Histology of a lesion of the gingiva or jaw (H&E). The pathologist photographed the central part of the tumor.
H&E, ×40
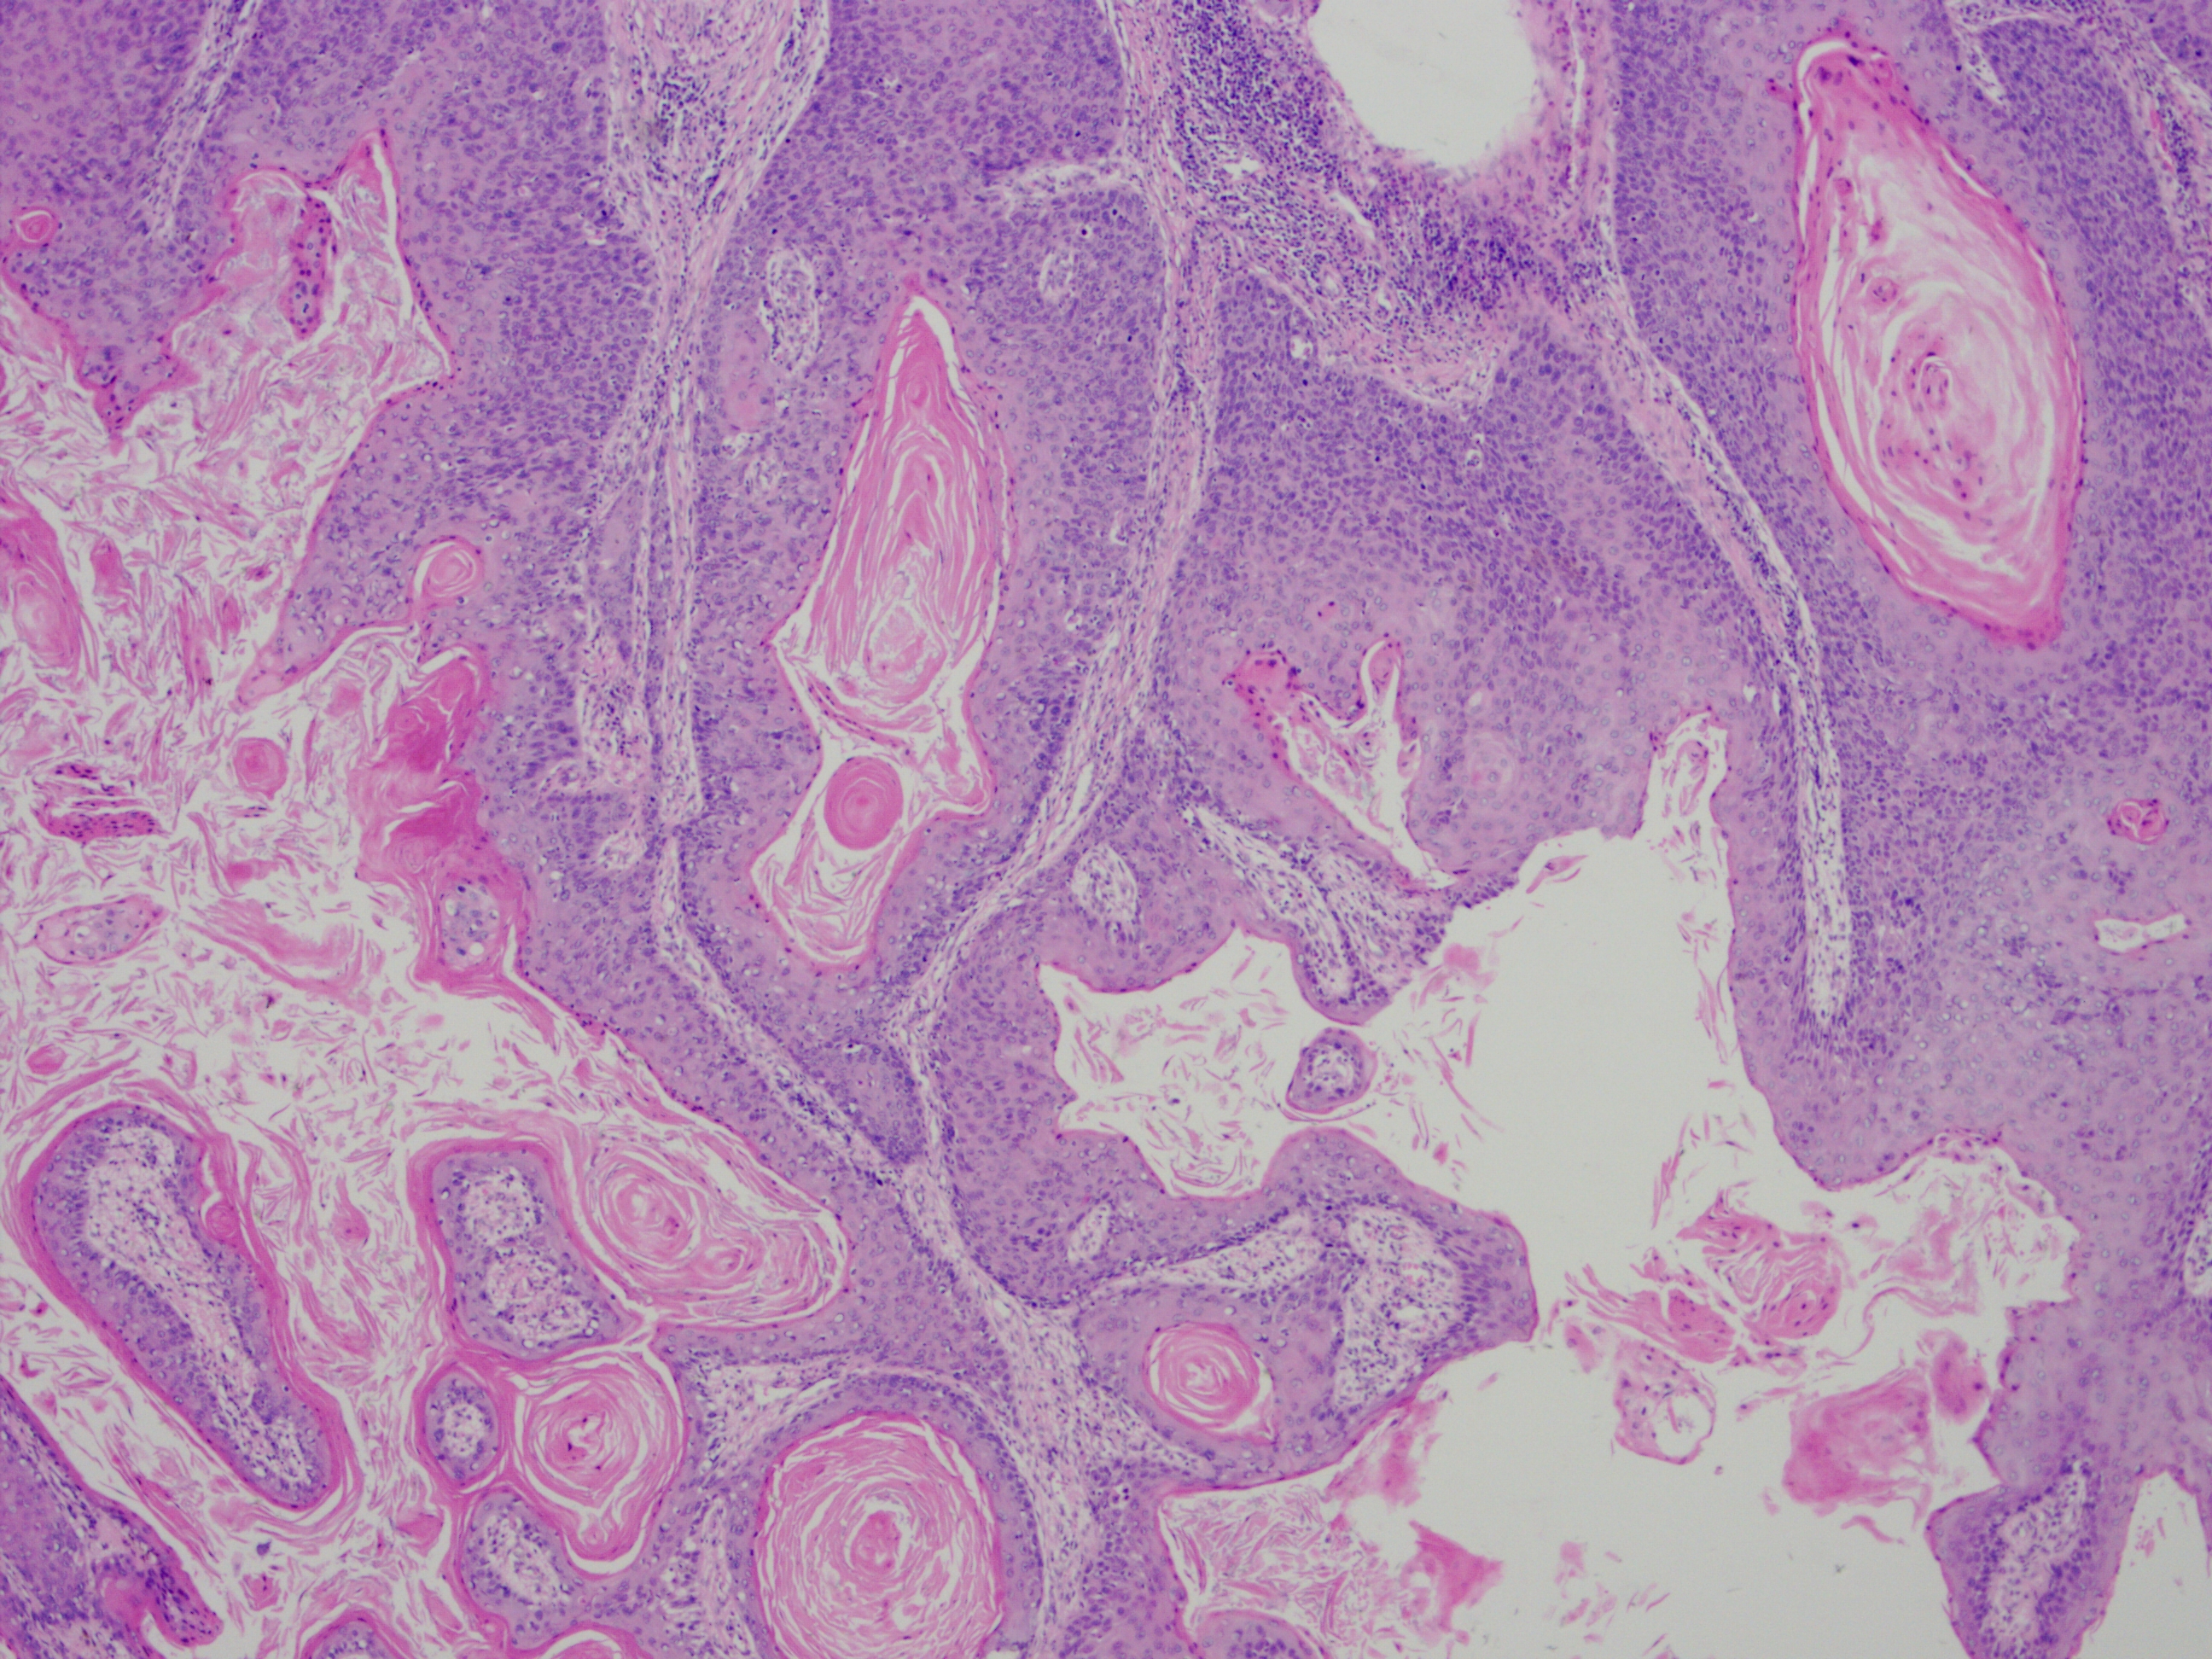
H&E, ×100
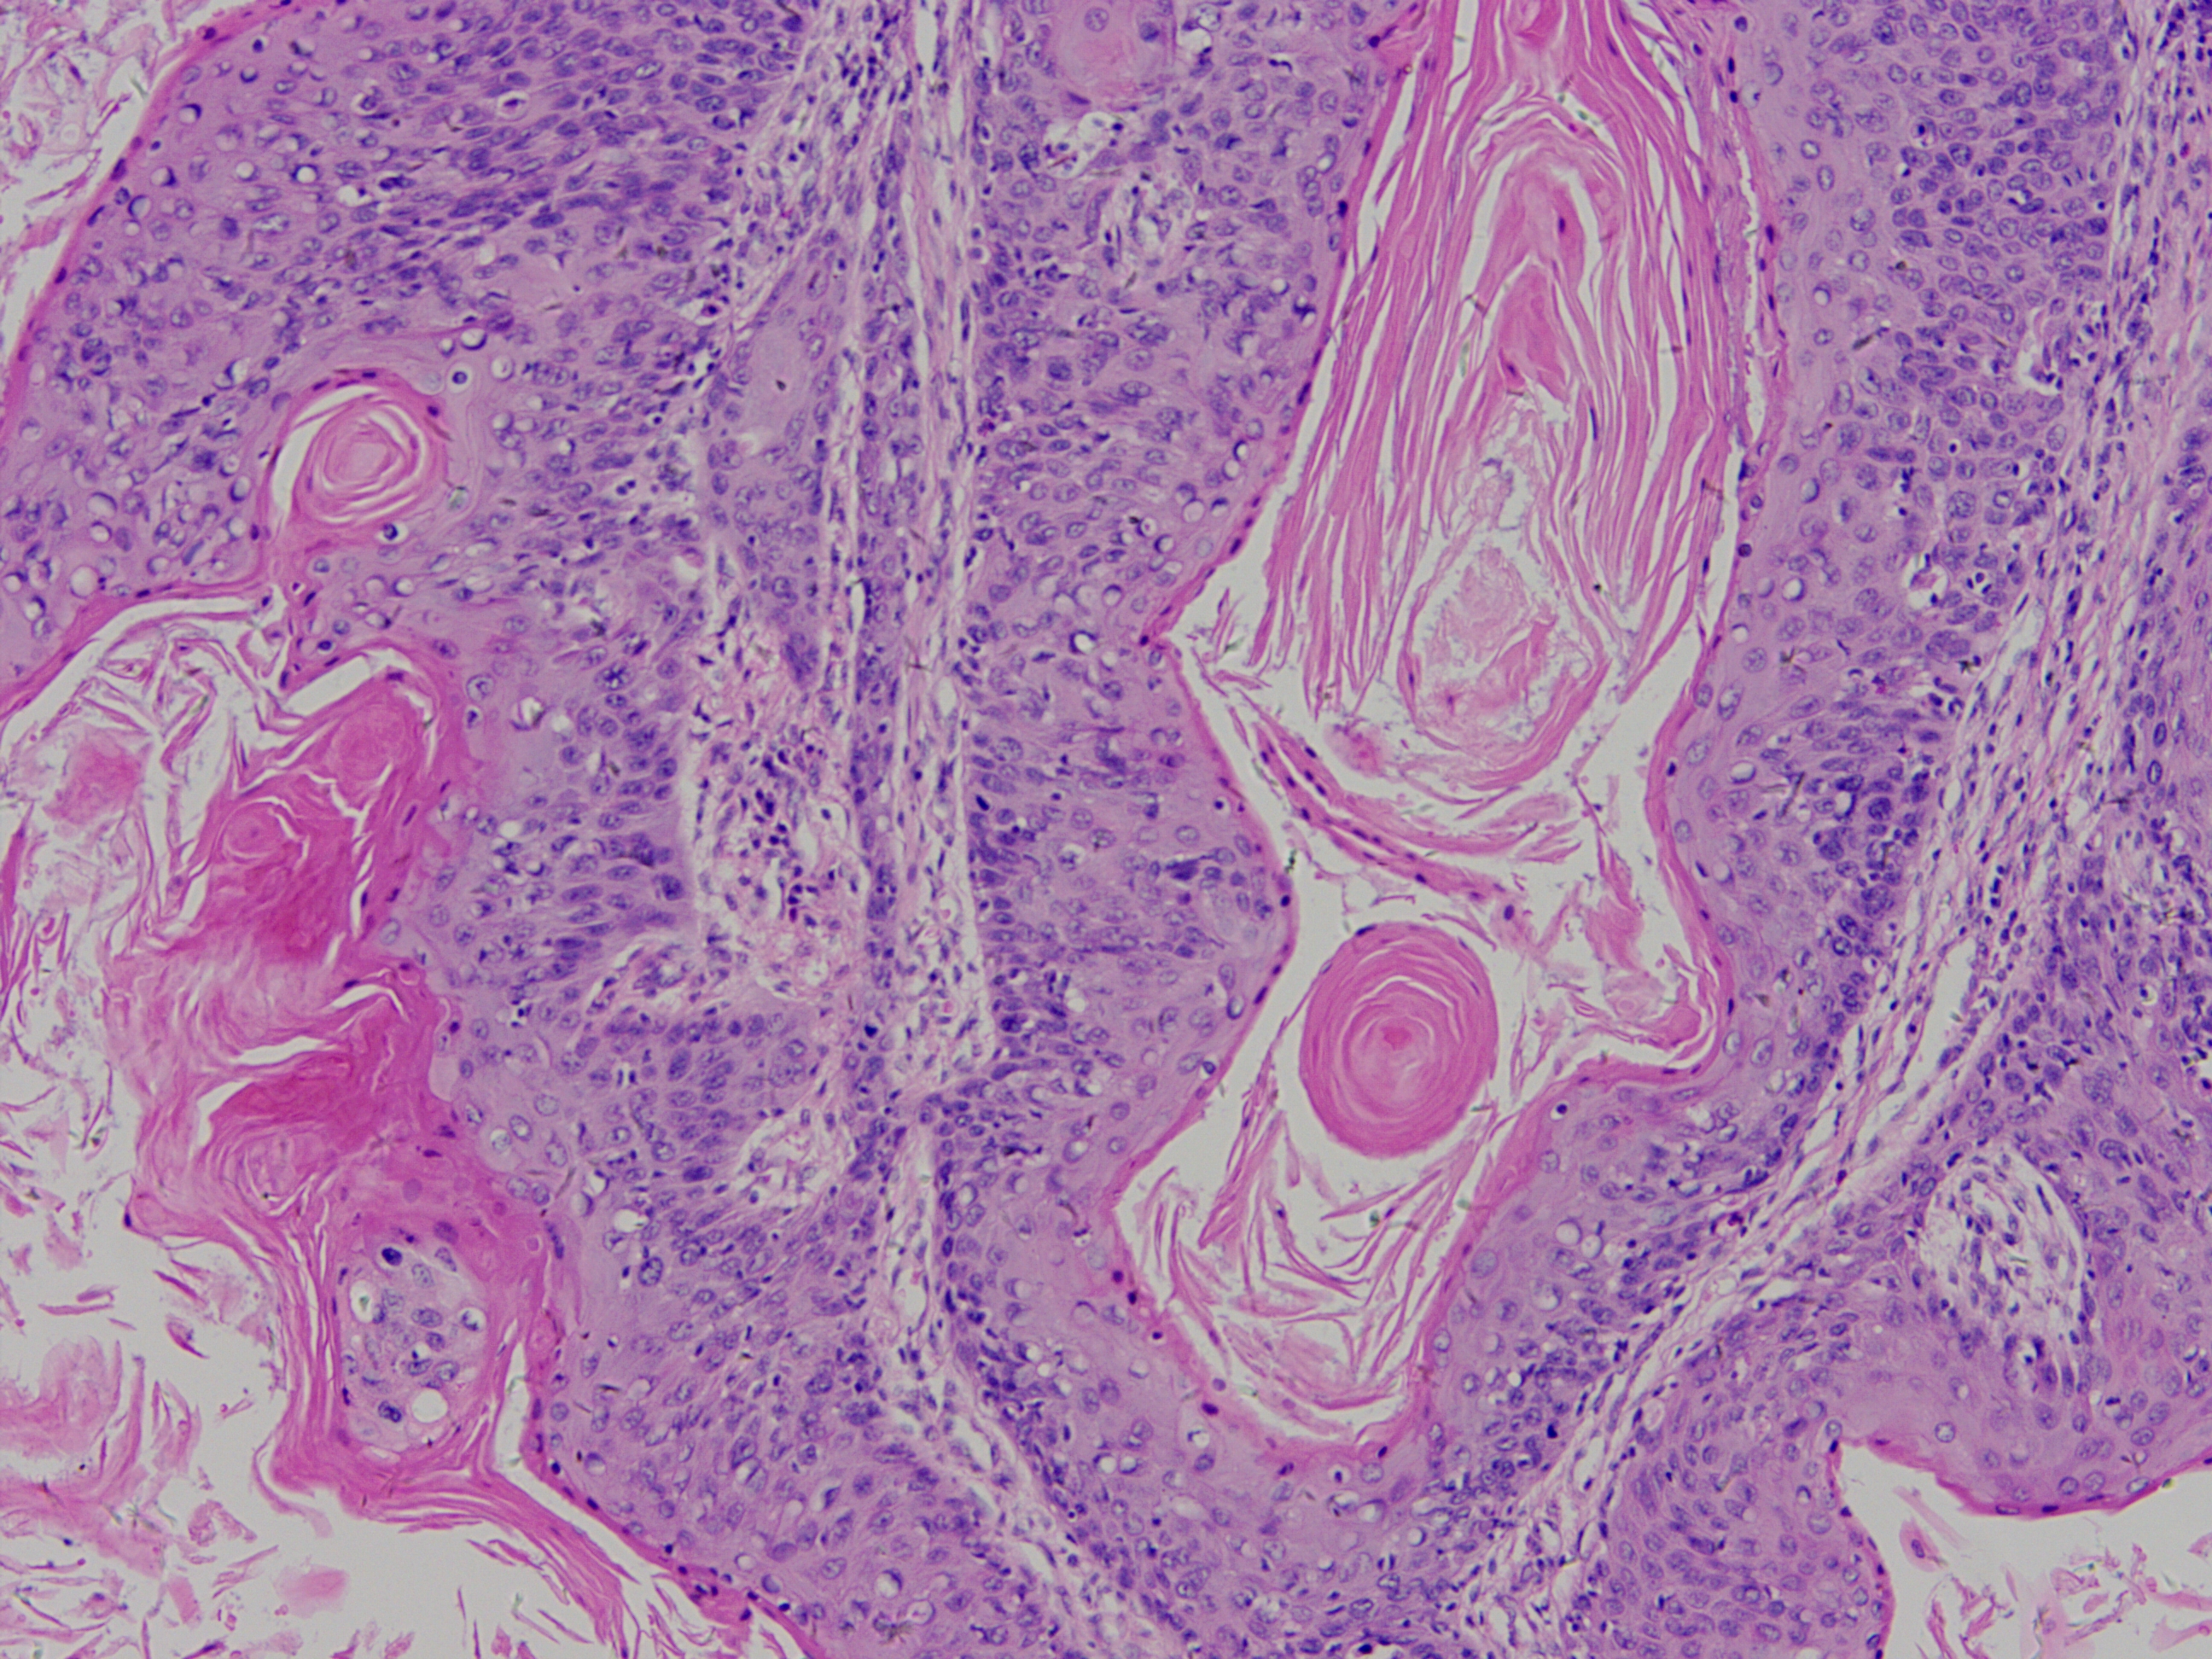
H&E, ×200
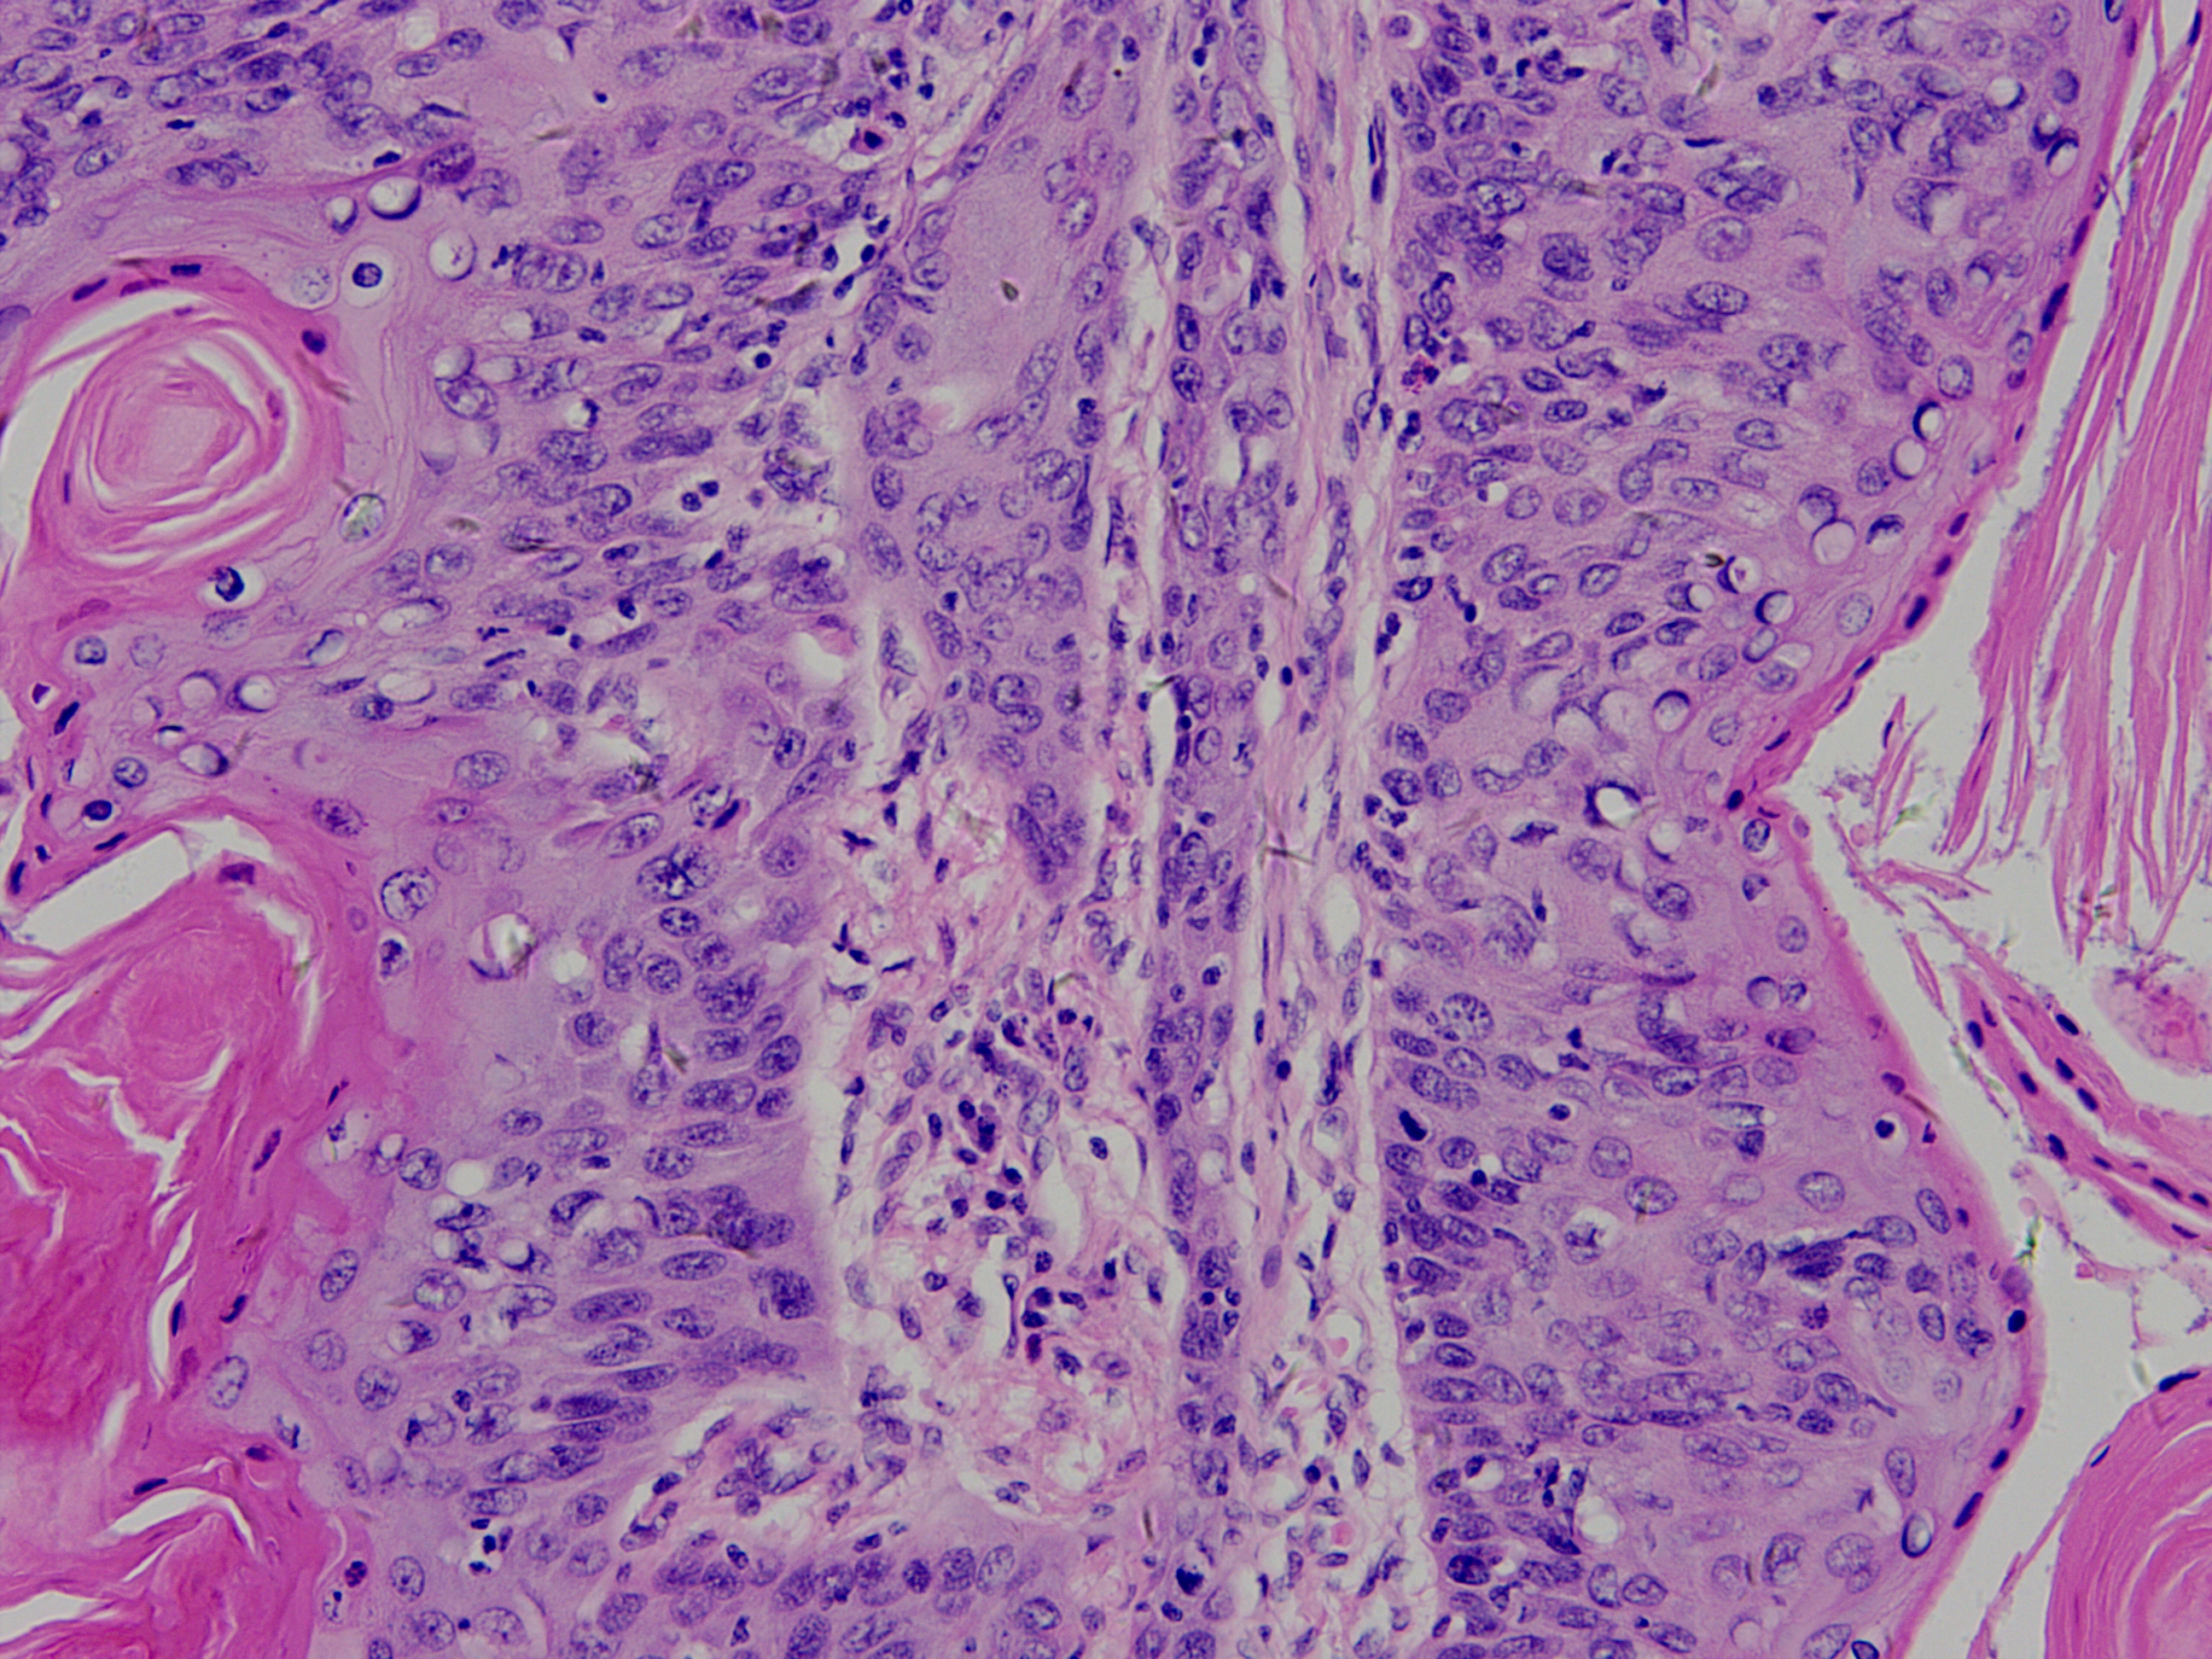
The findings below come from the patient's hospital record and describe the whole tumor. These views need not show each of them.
Diagnosis: oral squamous cell carcinoma
Histologic grade: well differentiated
Perineural invasion (PNI): not noted
Vascular invasion: not noted
Regional lymph node metastasis: not noted
Resection margin: clear of tumor